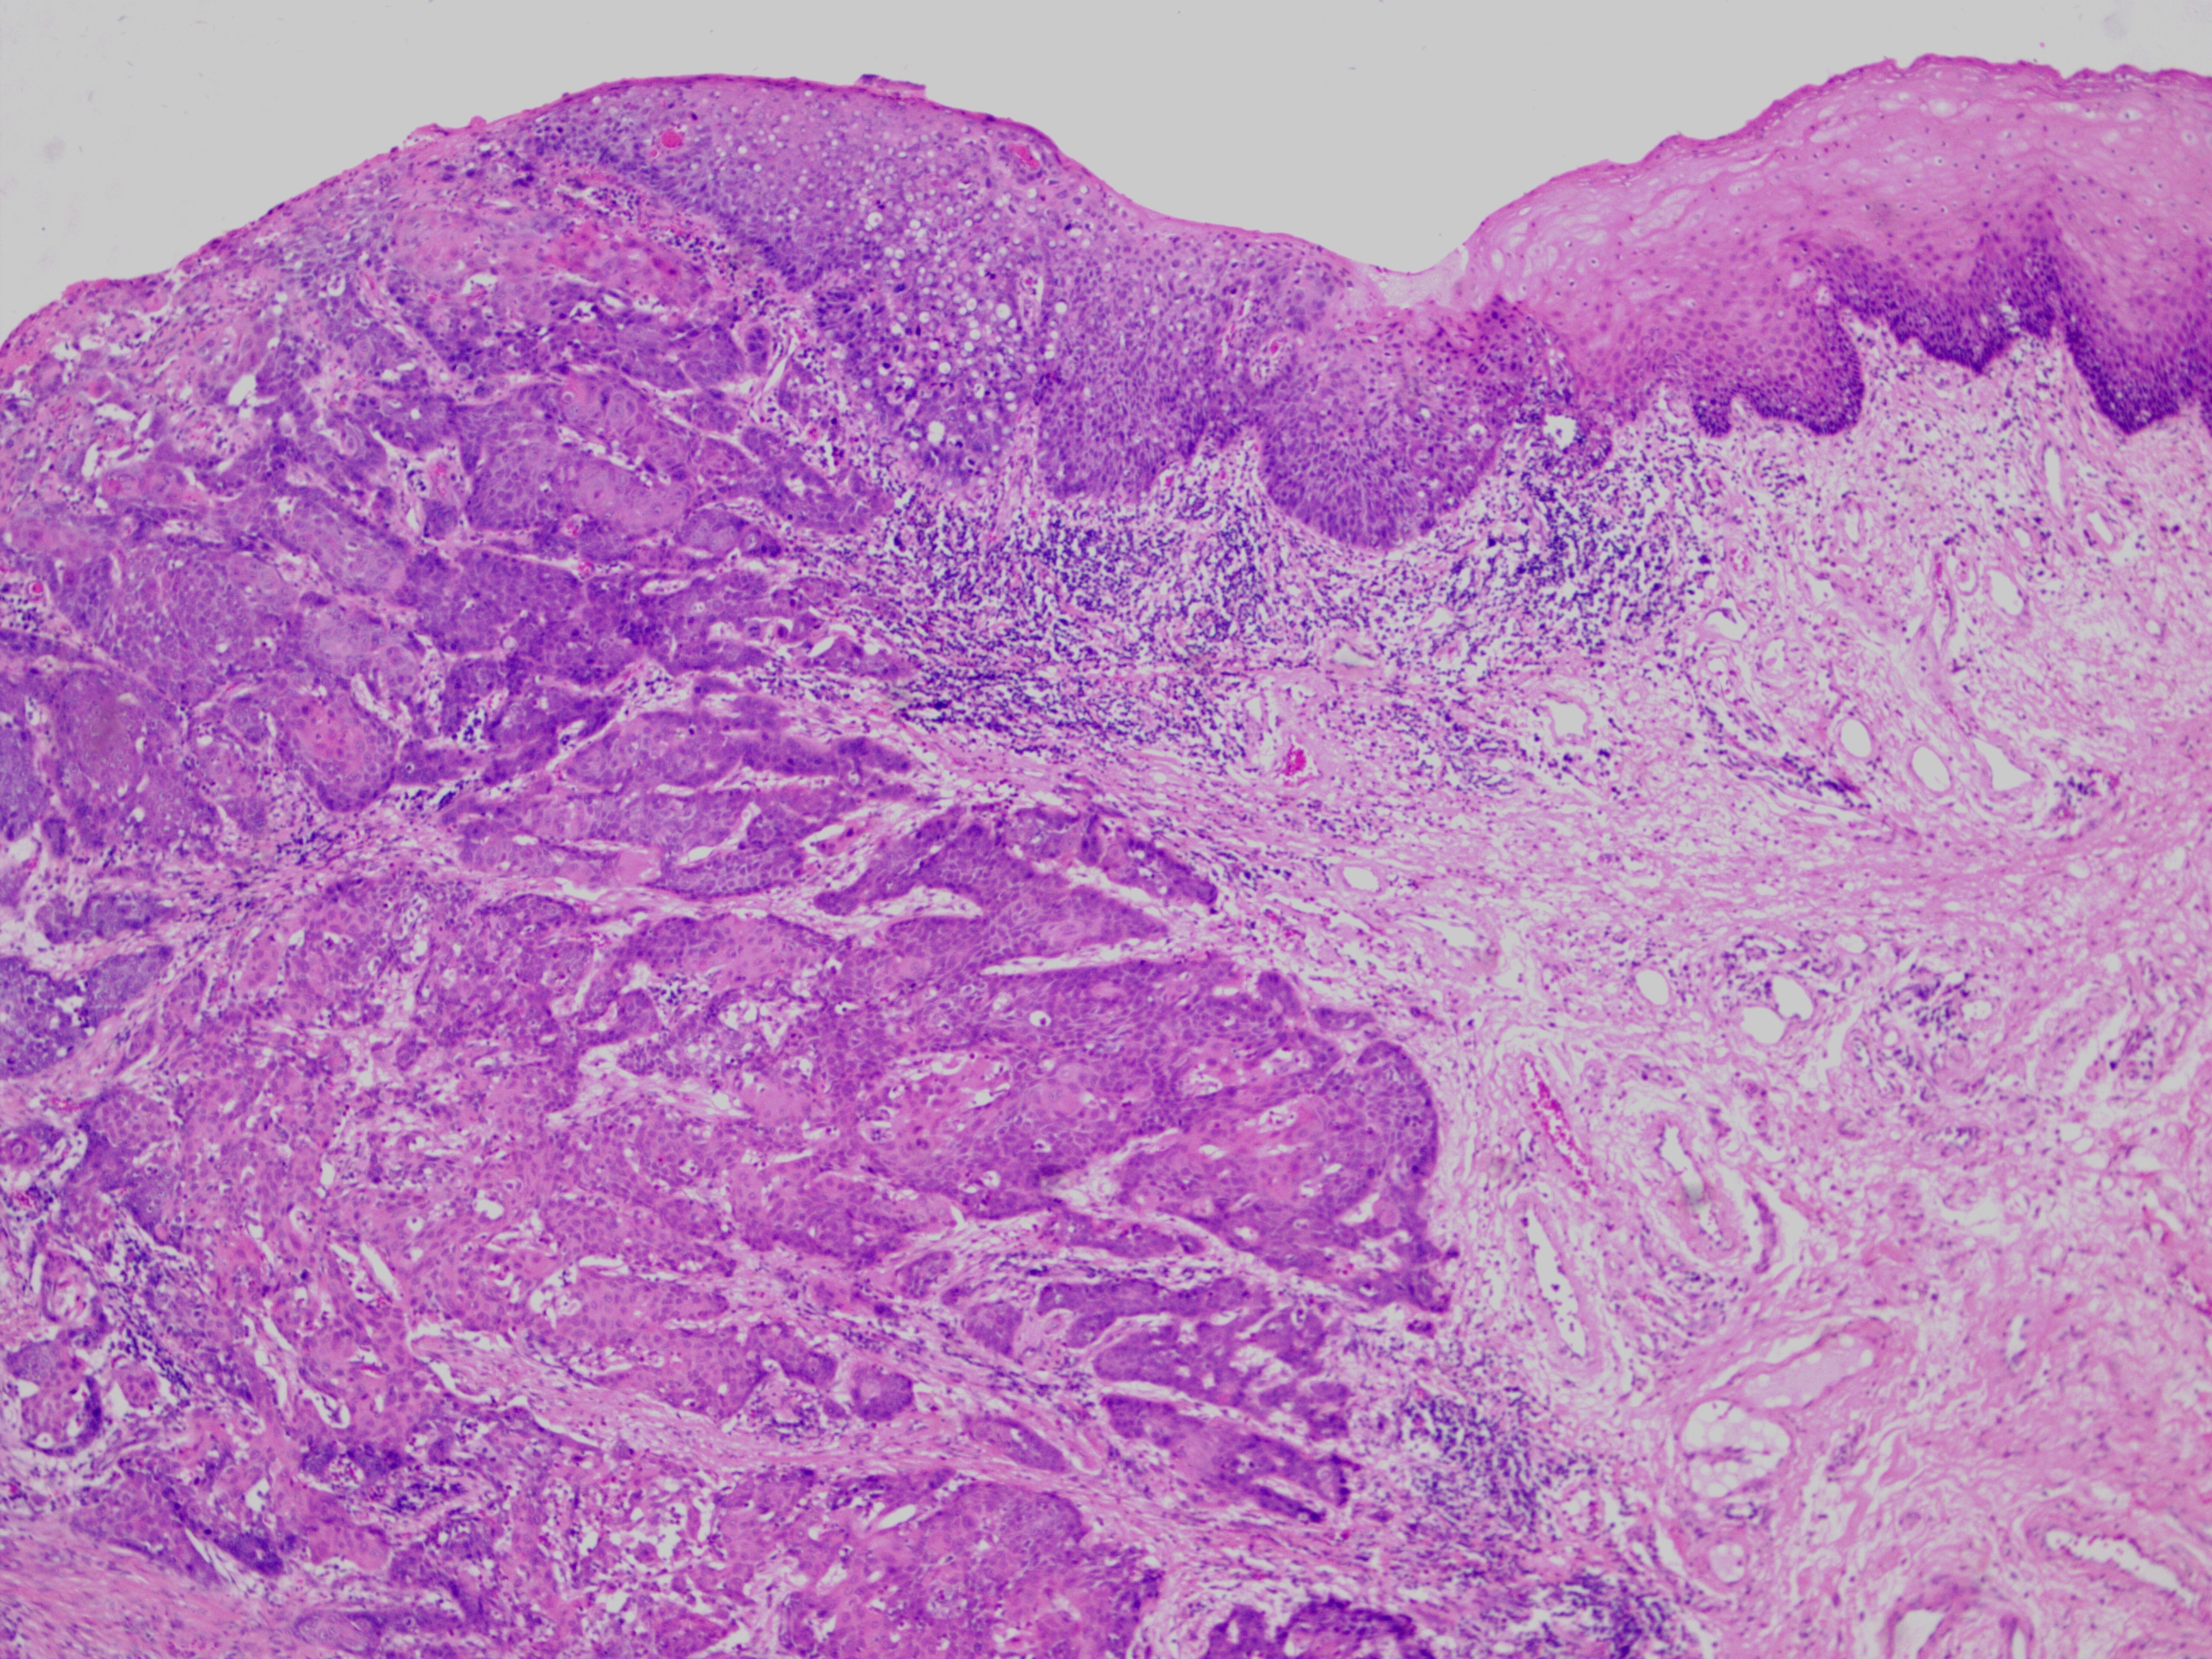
Above: total magnification 40×.
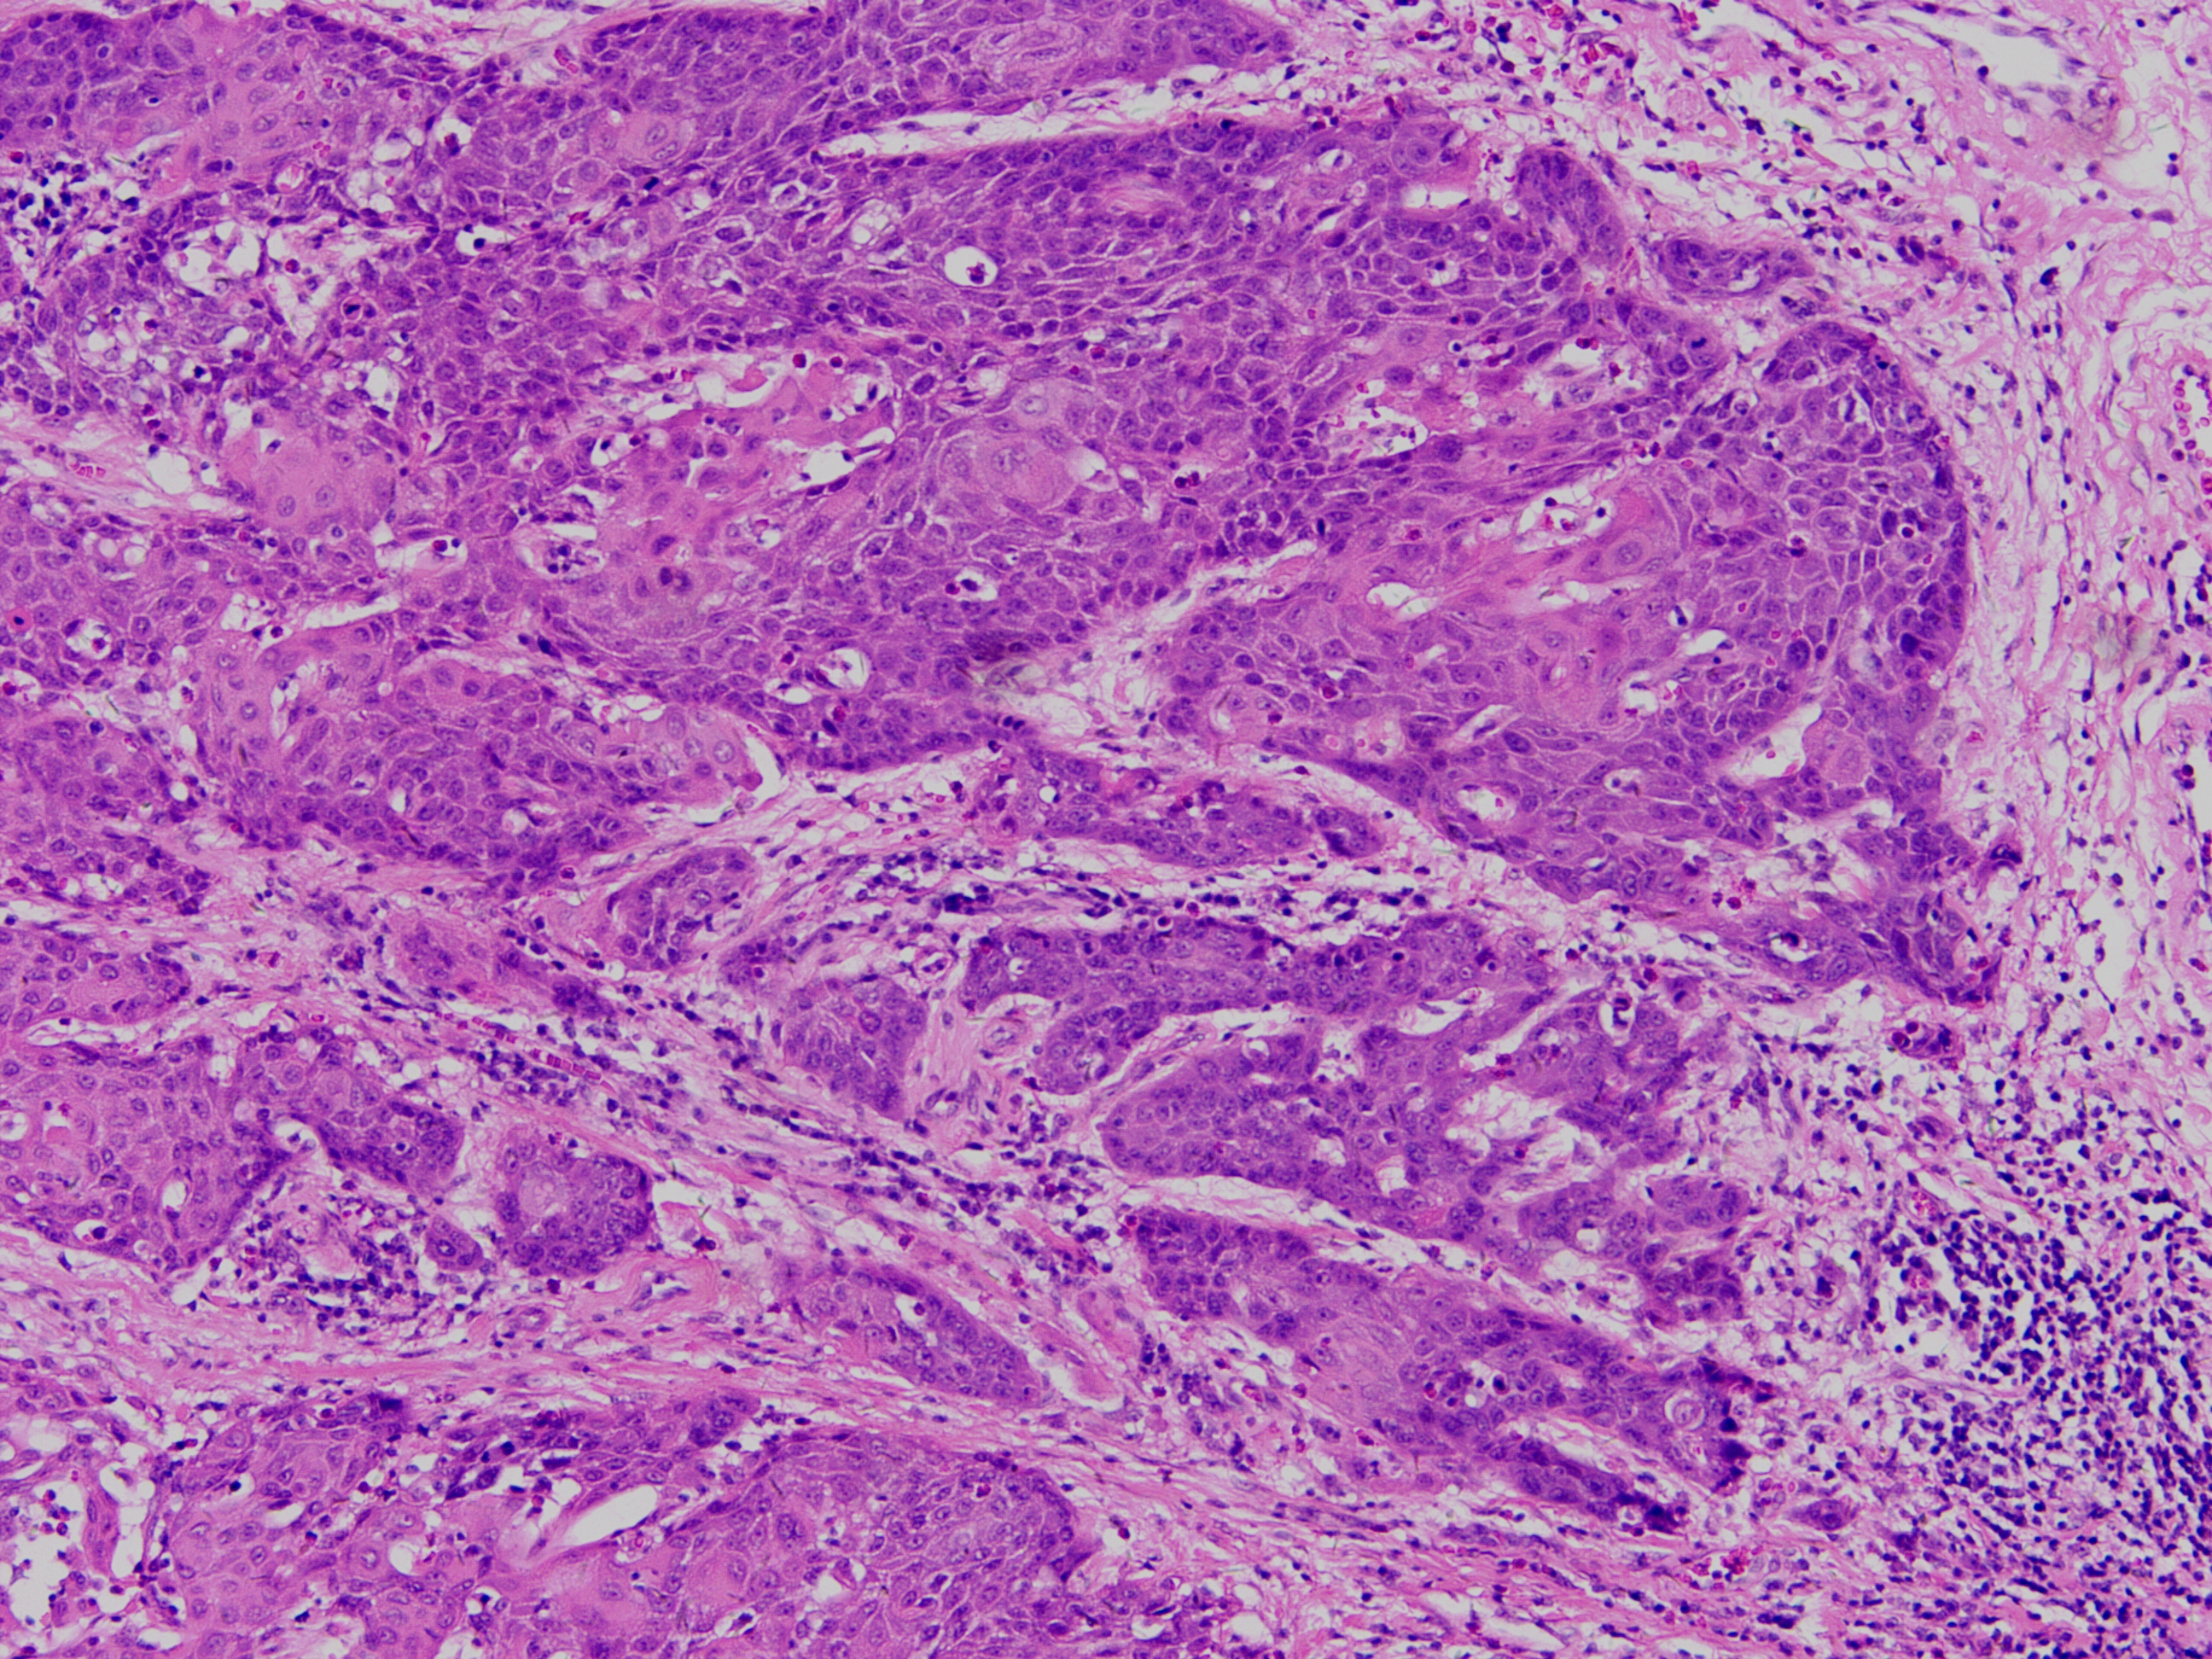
Above: total magnification 100×.
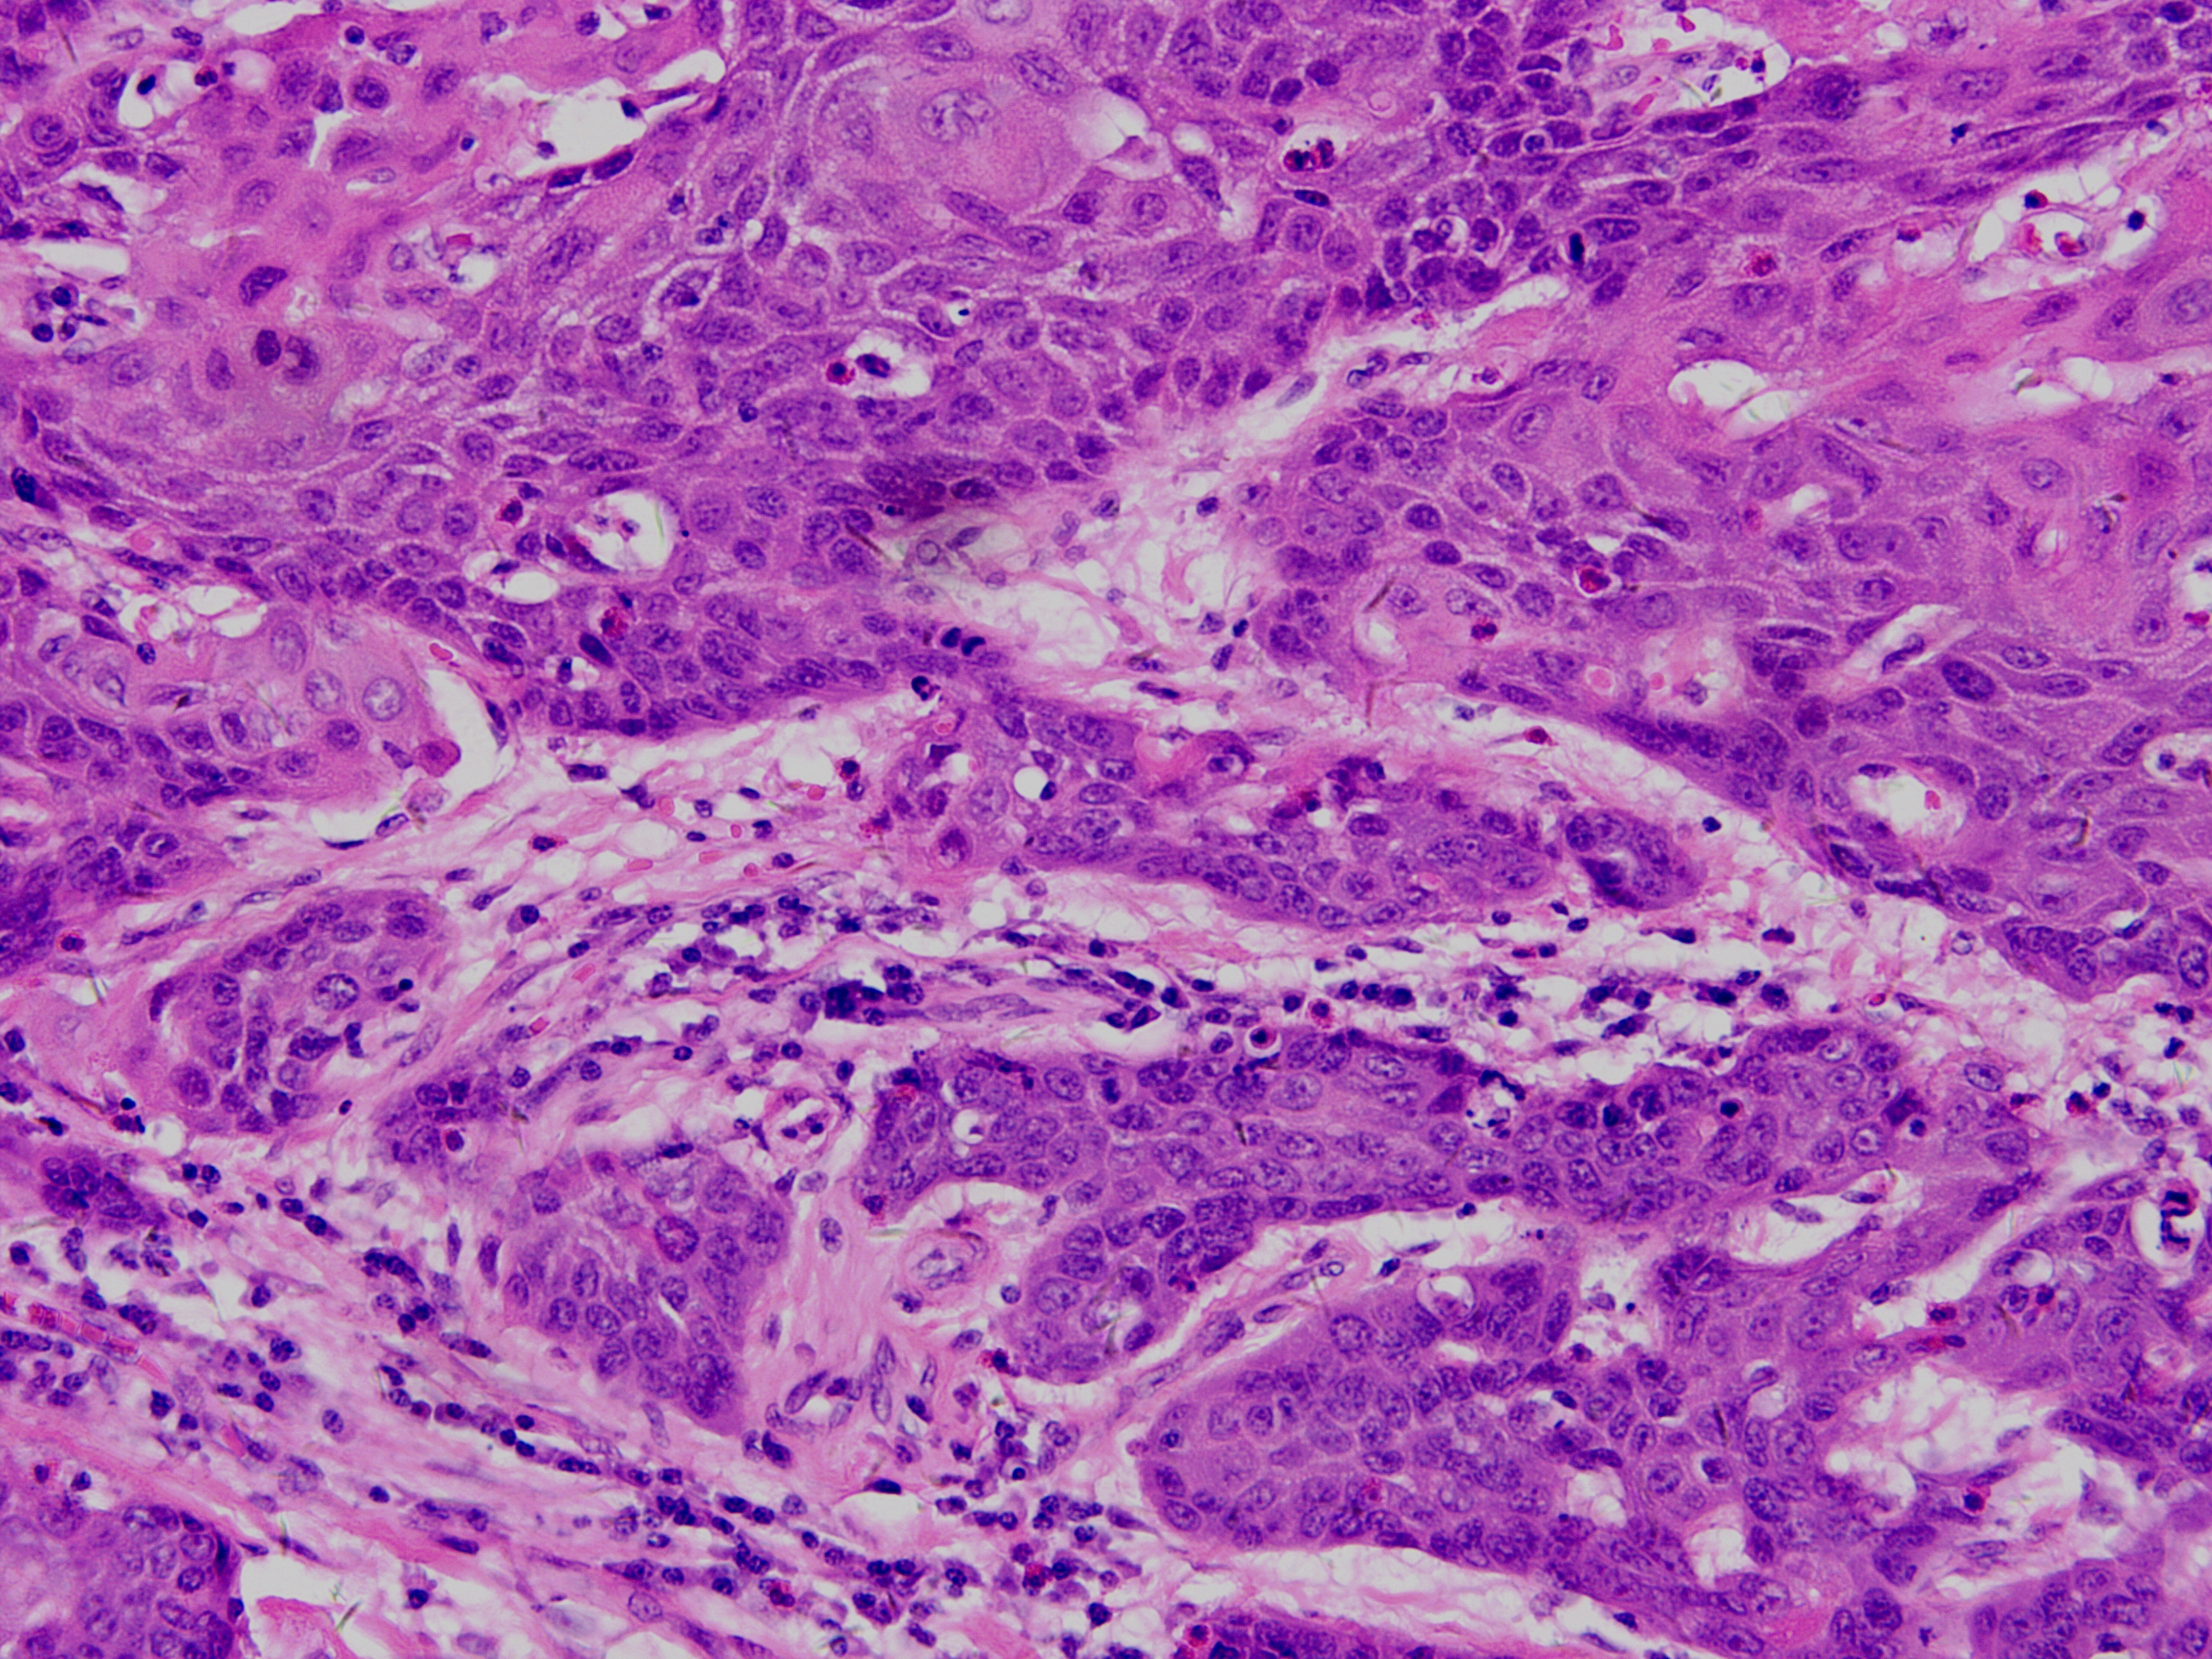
Above: total magnification 200×.
Histology of a lesion of the floor of the mouth (H&E). The pathologist photographed the lesion.
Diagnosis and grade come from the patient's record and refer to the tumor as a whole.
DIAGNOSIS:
Moderately differentiated oral squamous cell carcinoma.